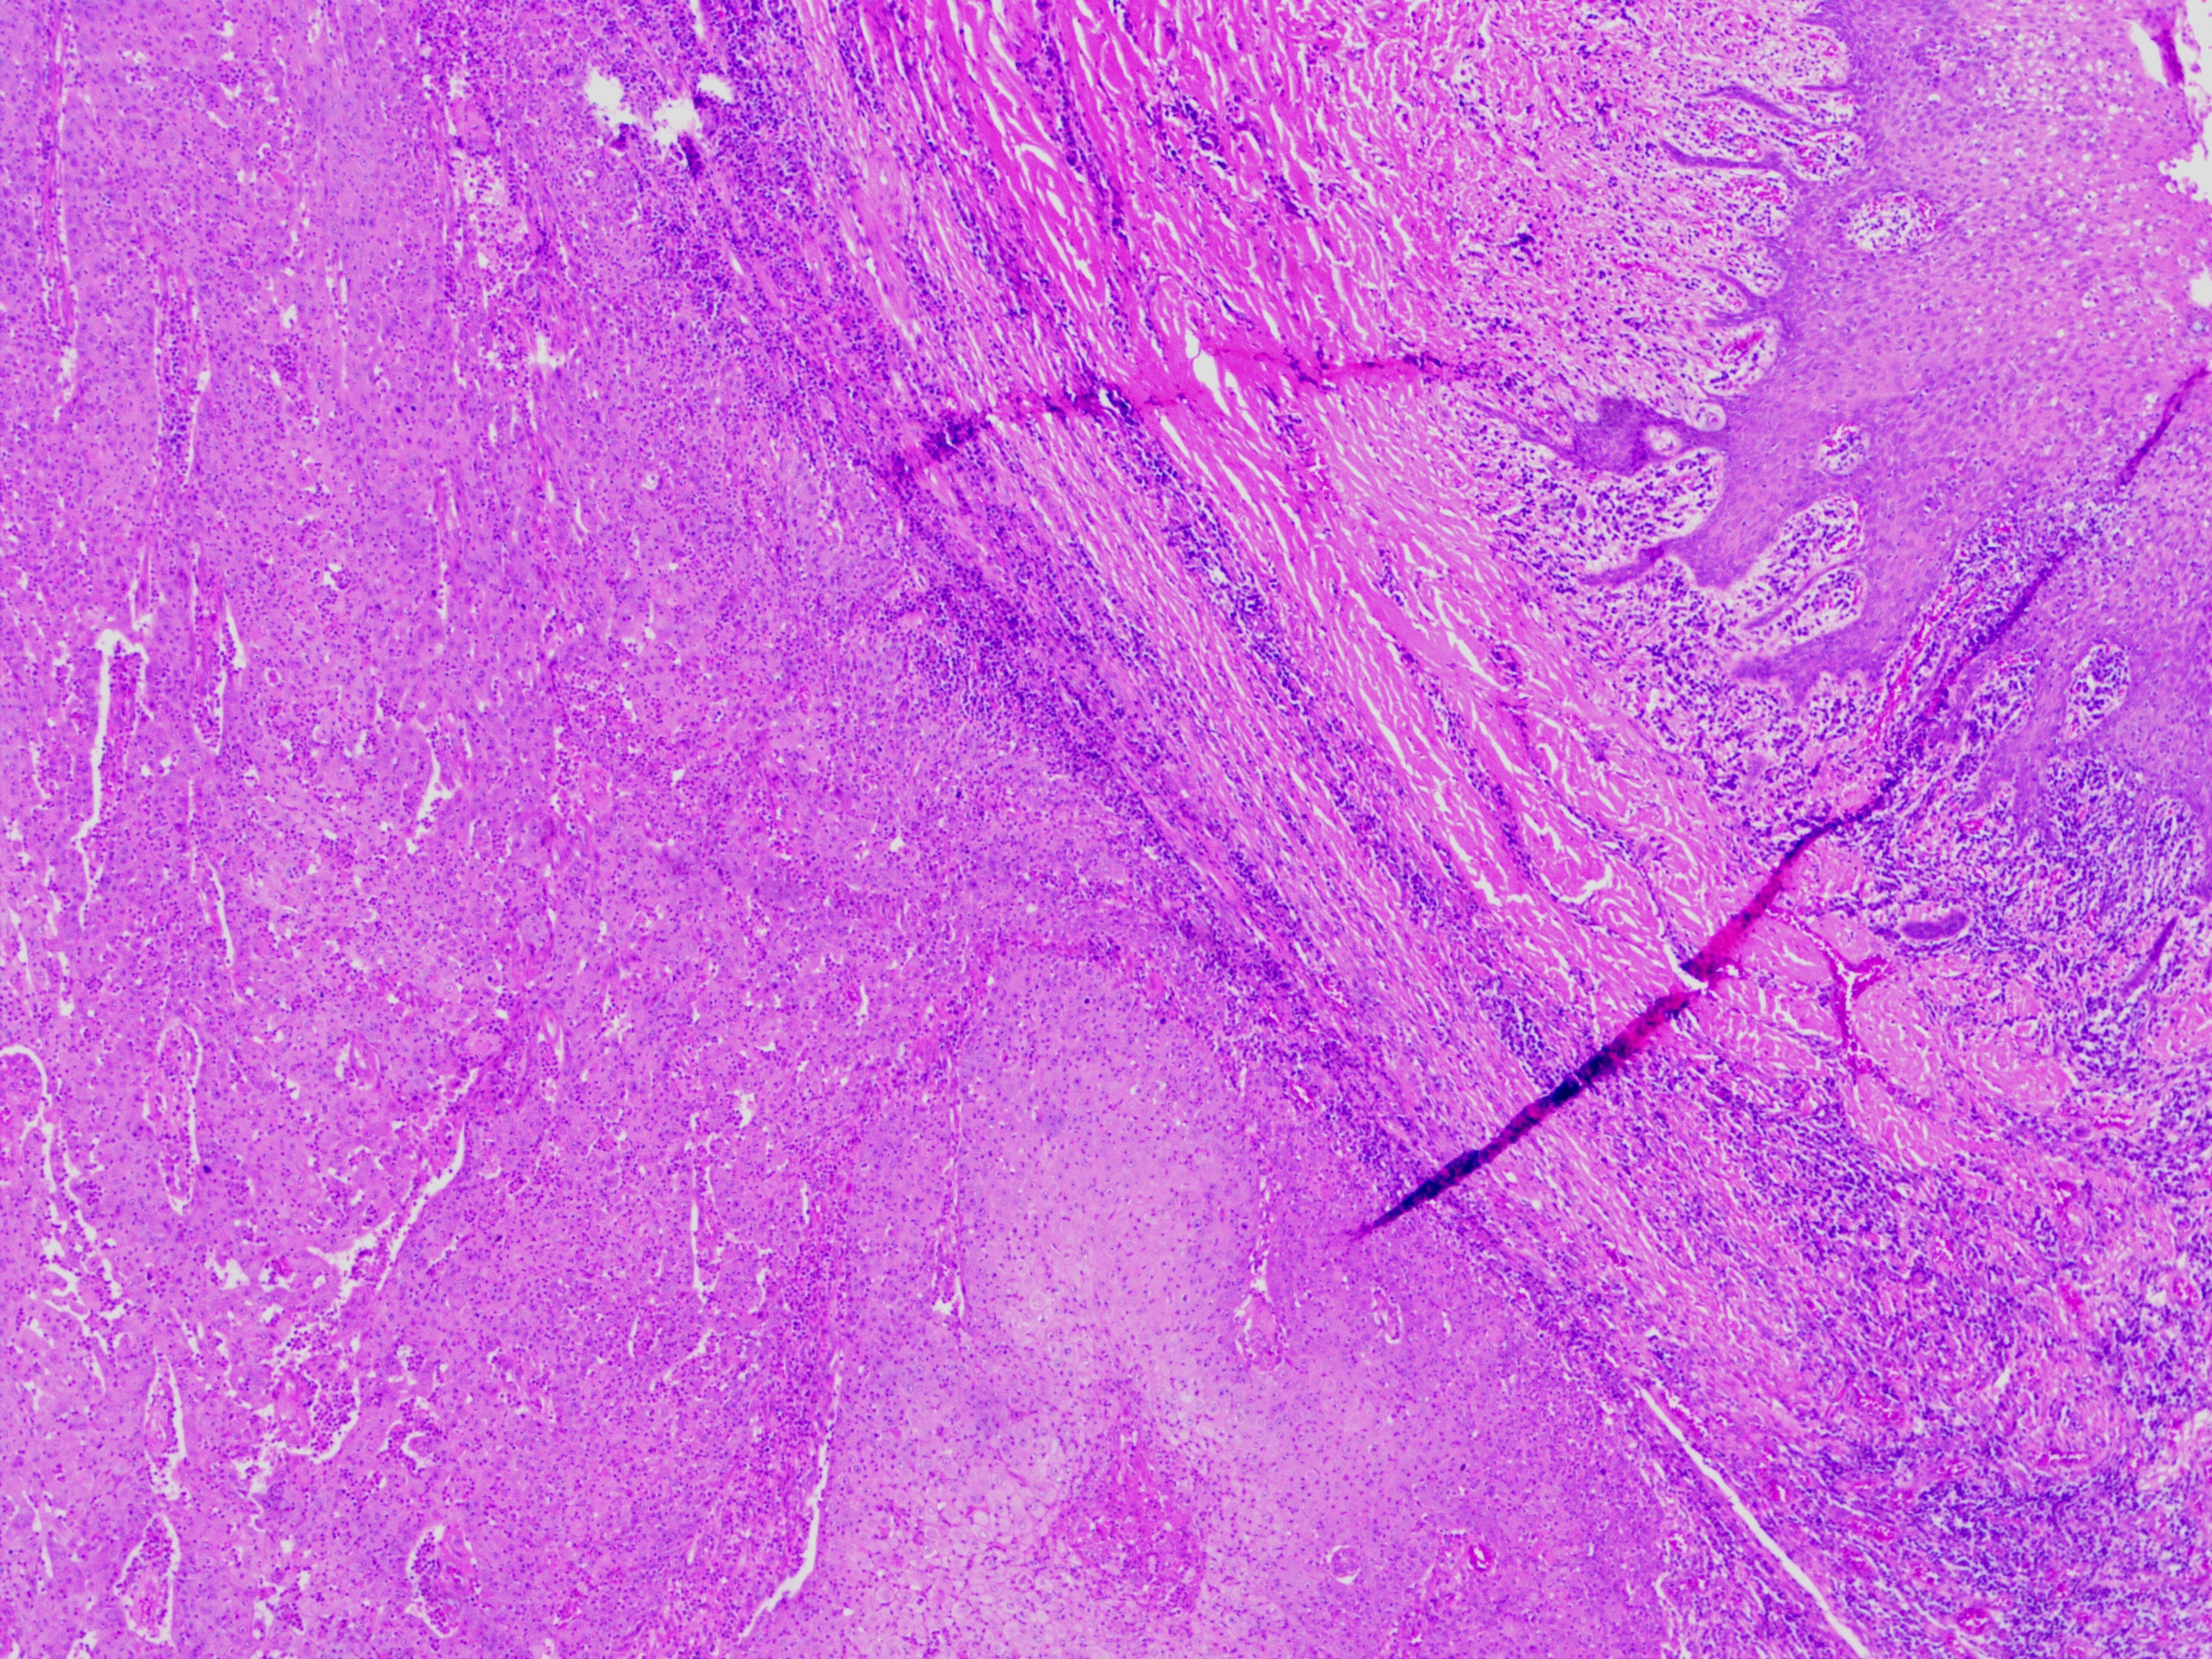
Figure 1. H&E, ×40.
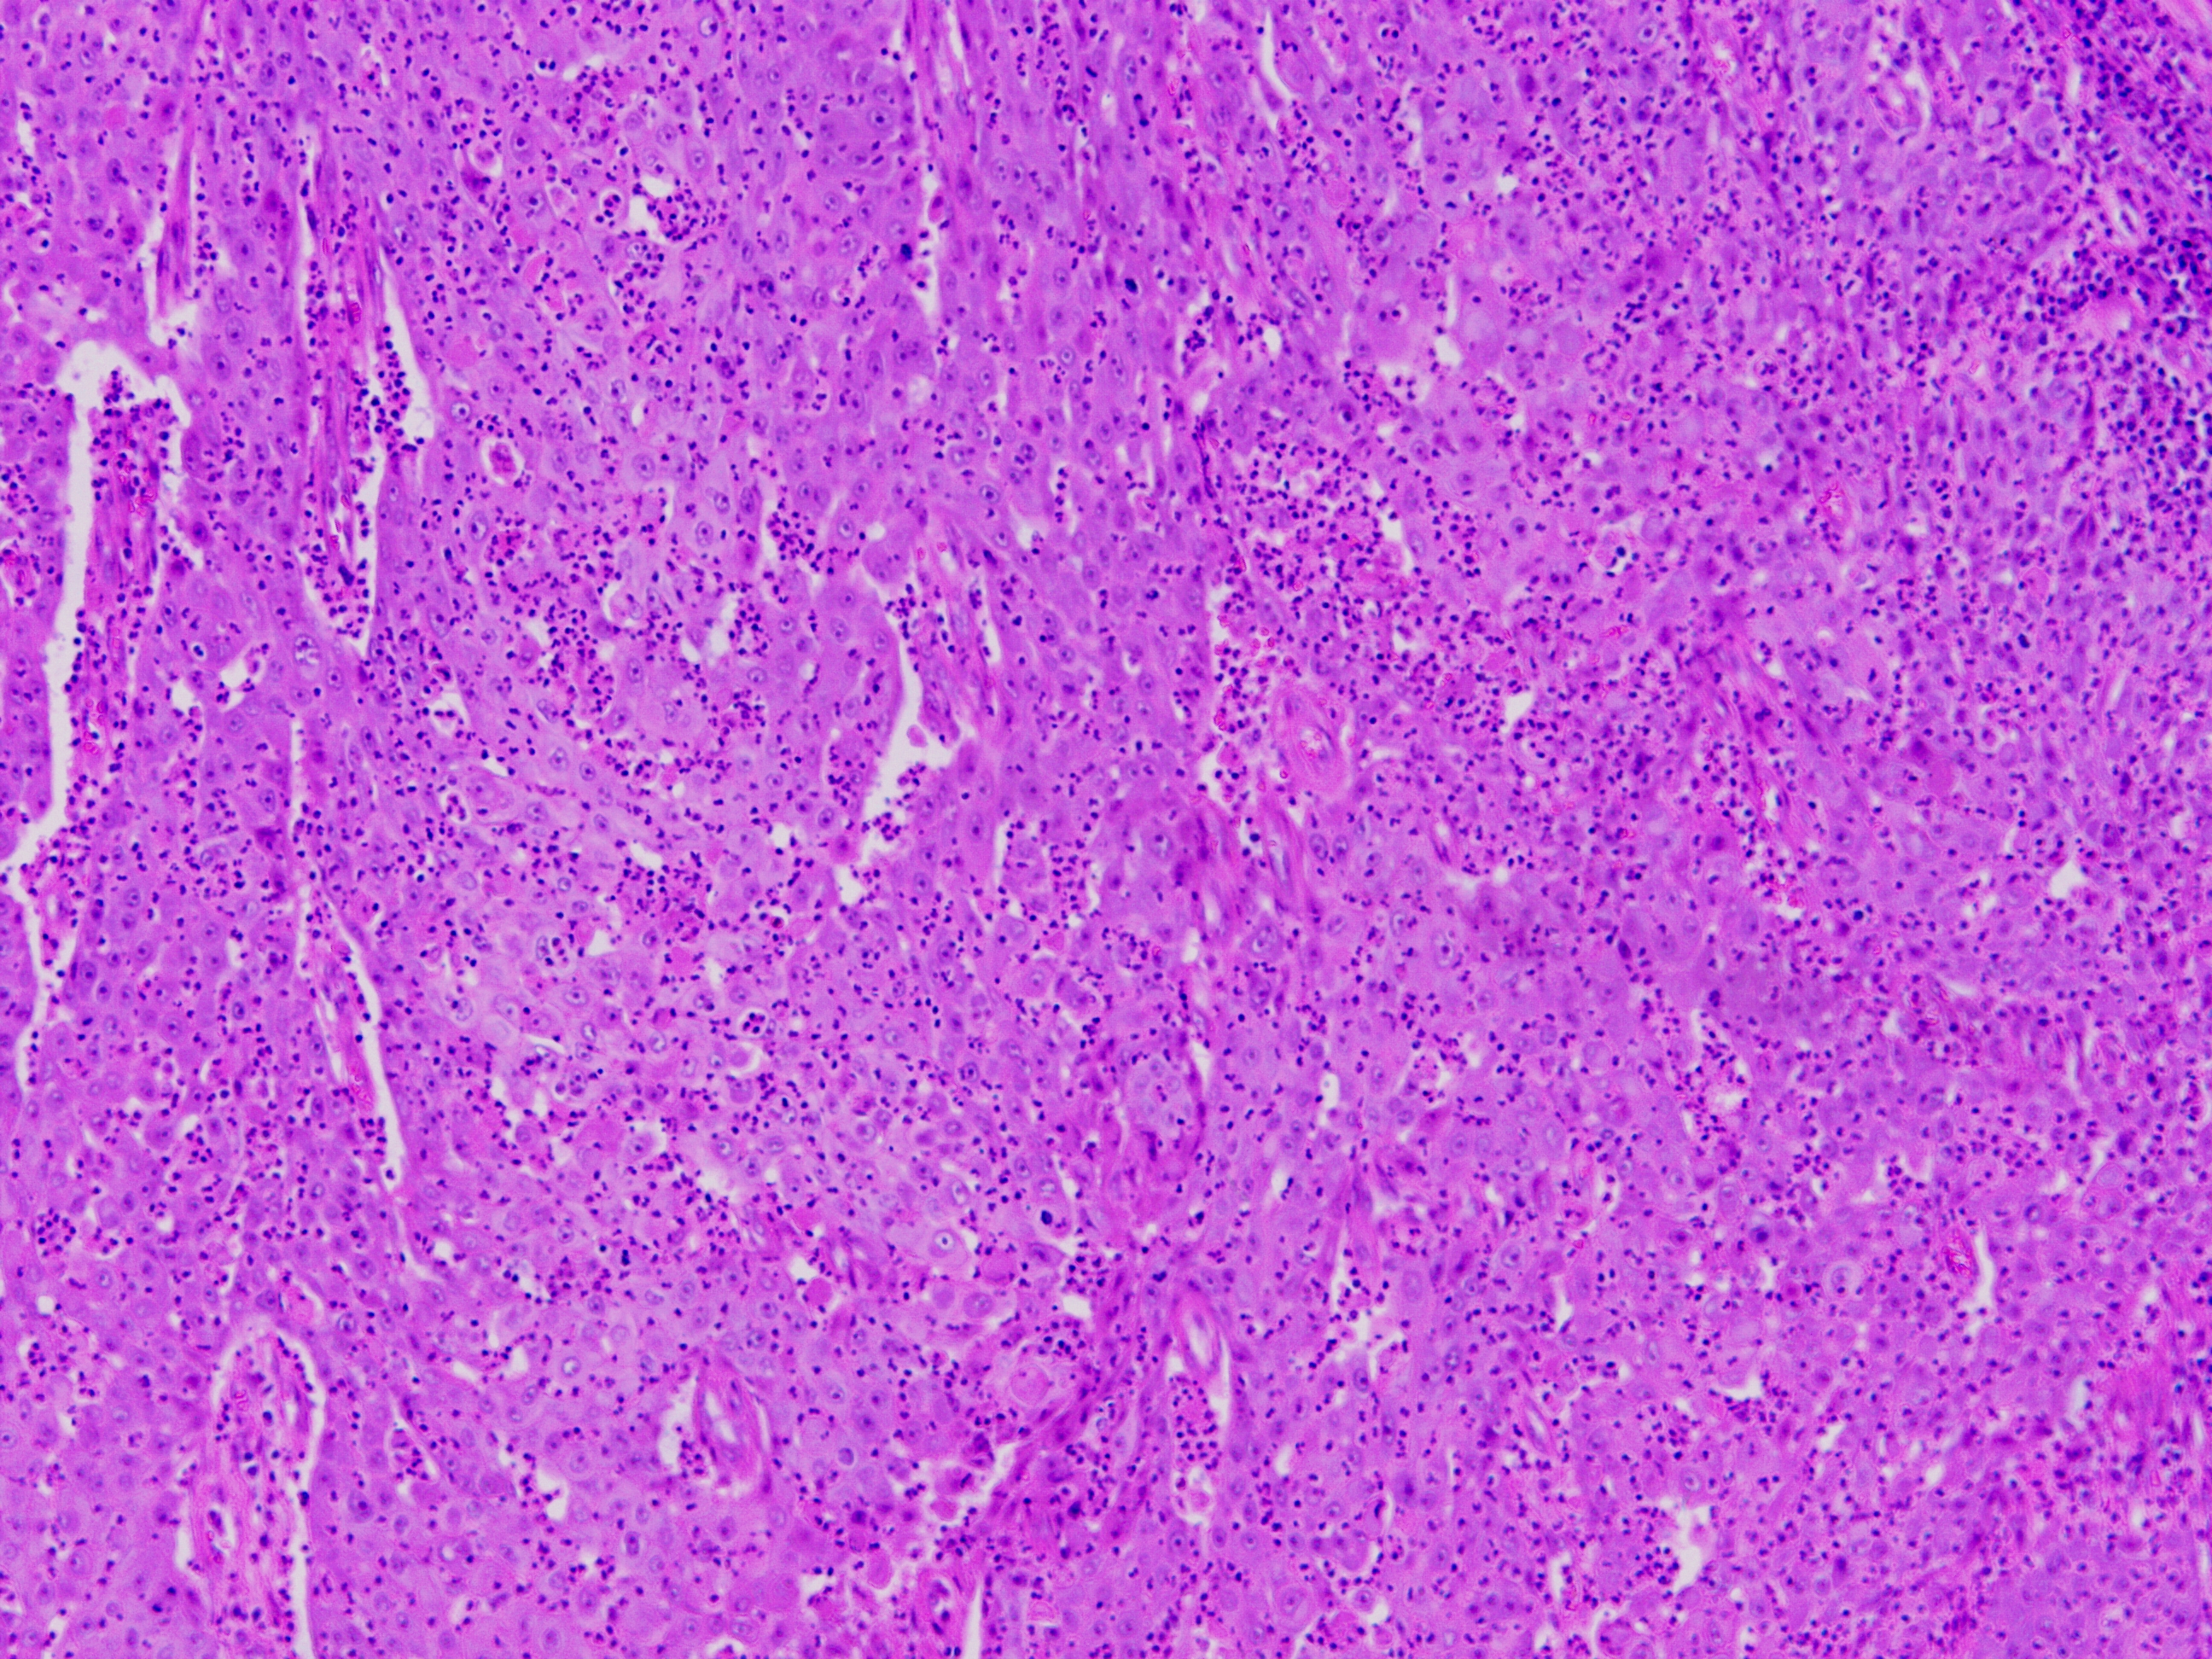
Figure 2. H&E, ×100.
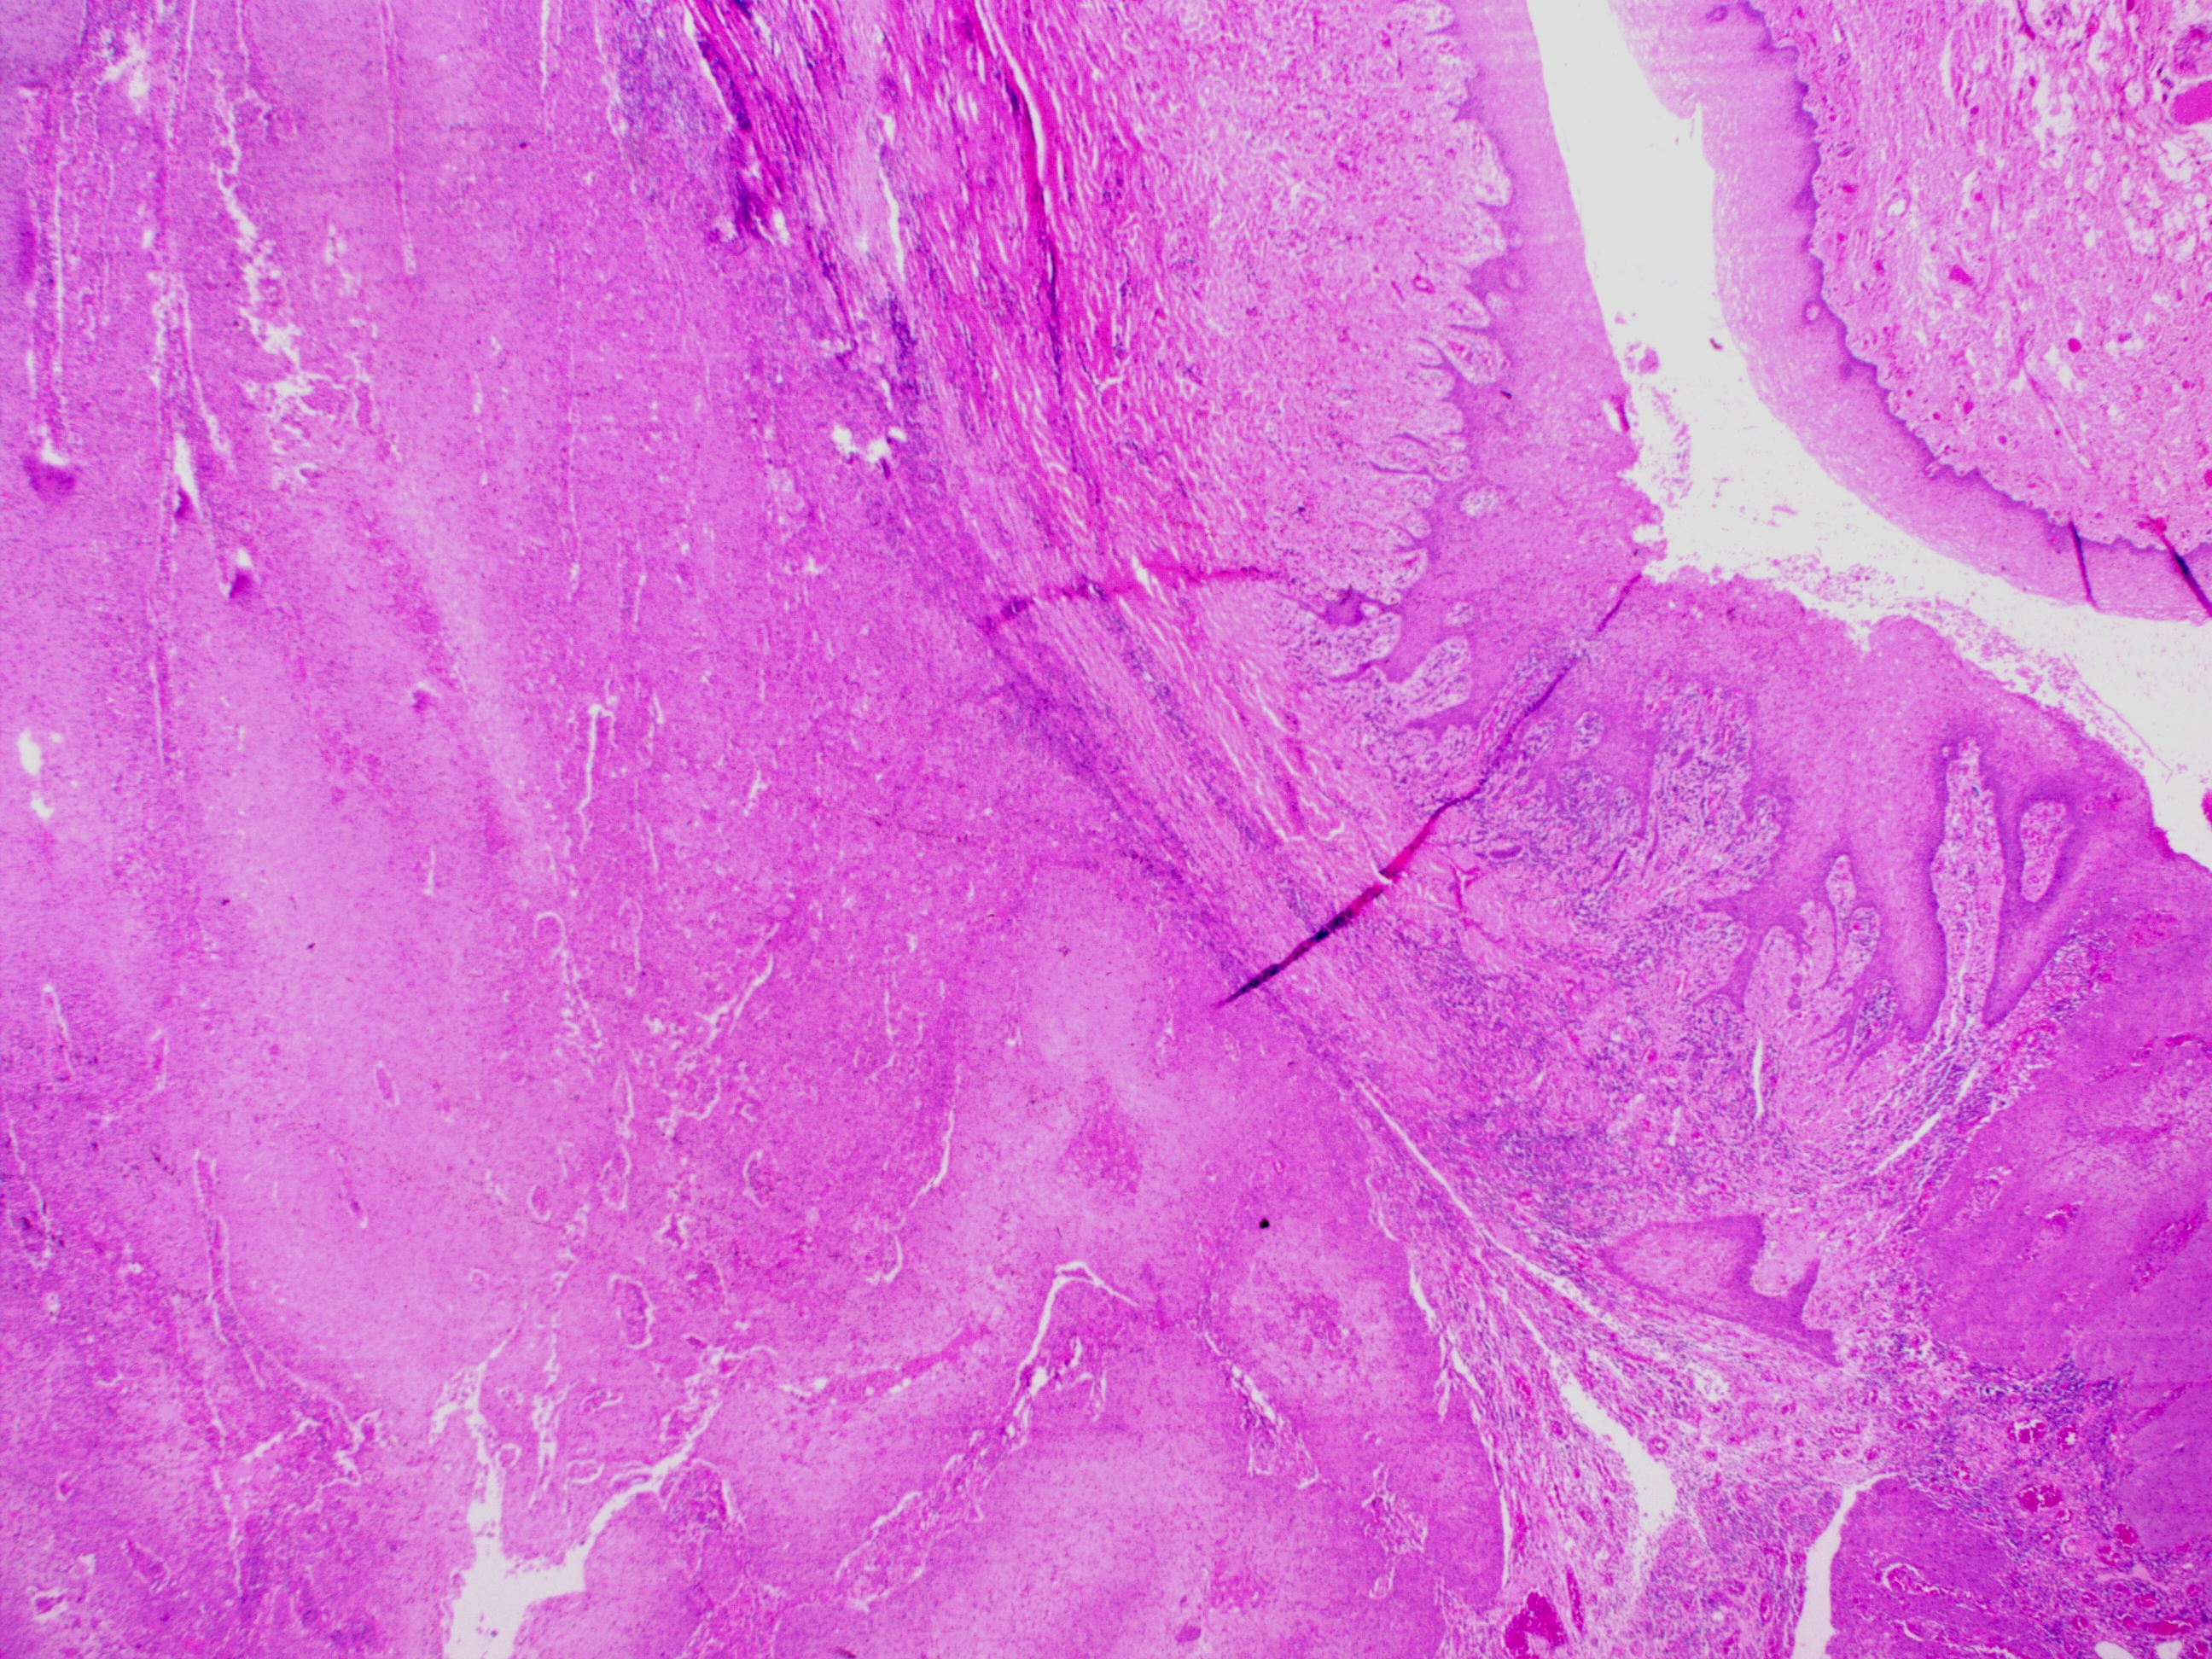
Figure 3. H&E, ×20.
Three microscope photos: a lesion removed from the gingiva or jaw, stained with H&E, showing the tumor.
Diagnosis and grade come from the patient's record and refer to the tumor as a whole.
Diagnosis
Squamous cell carcinoma (SCC), well differentiated.